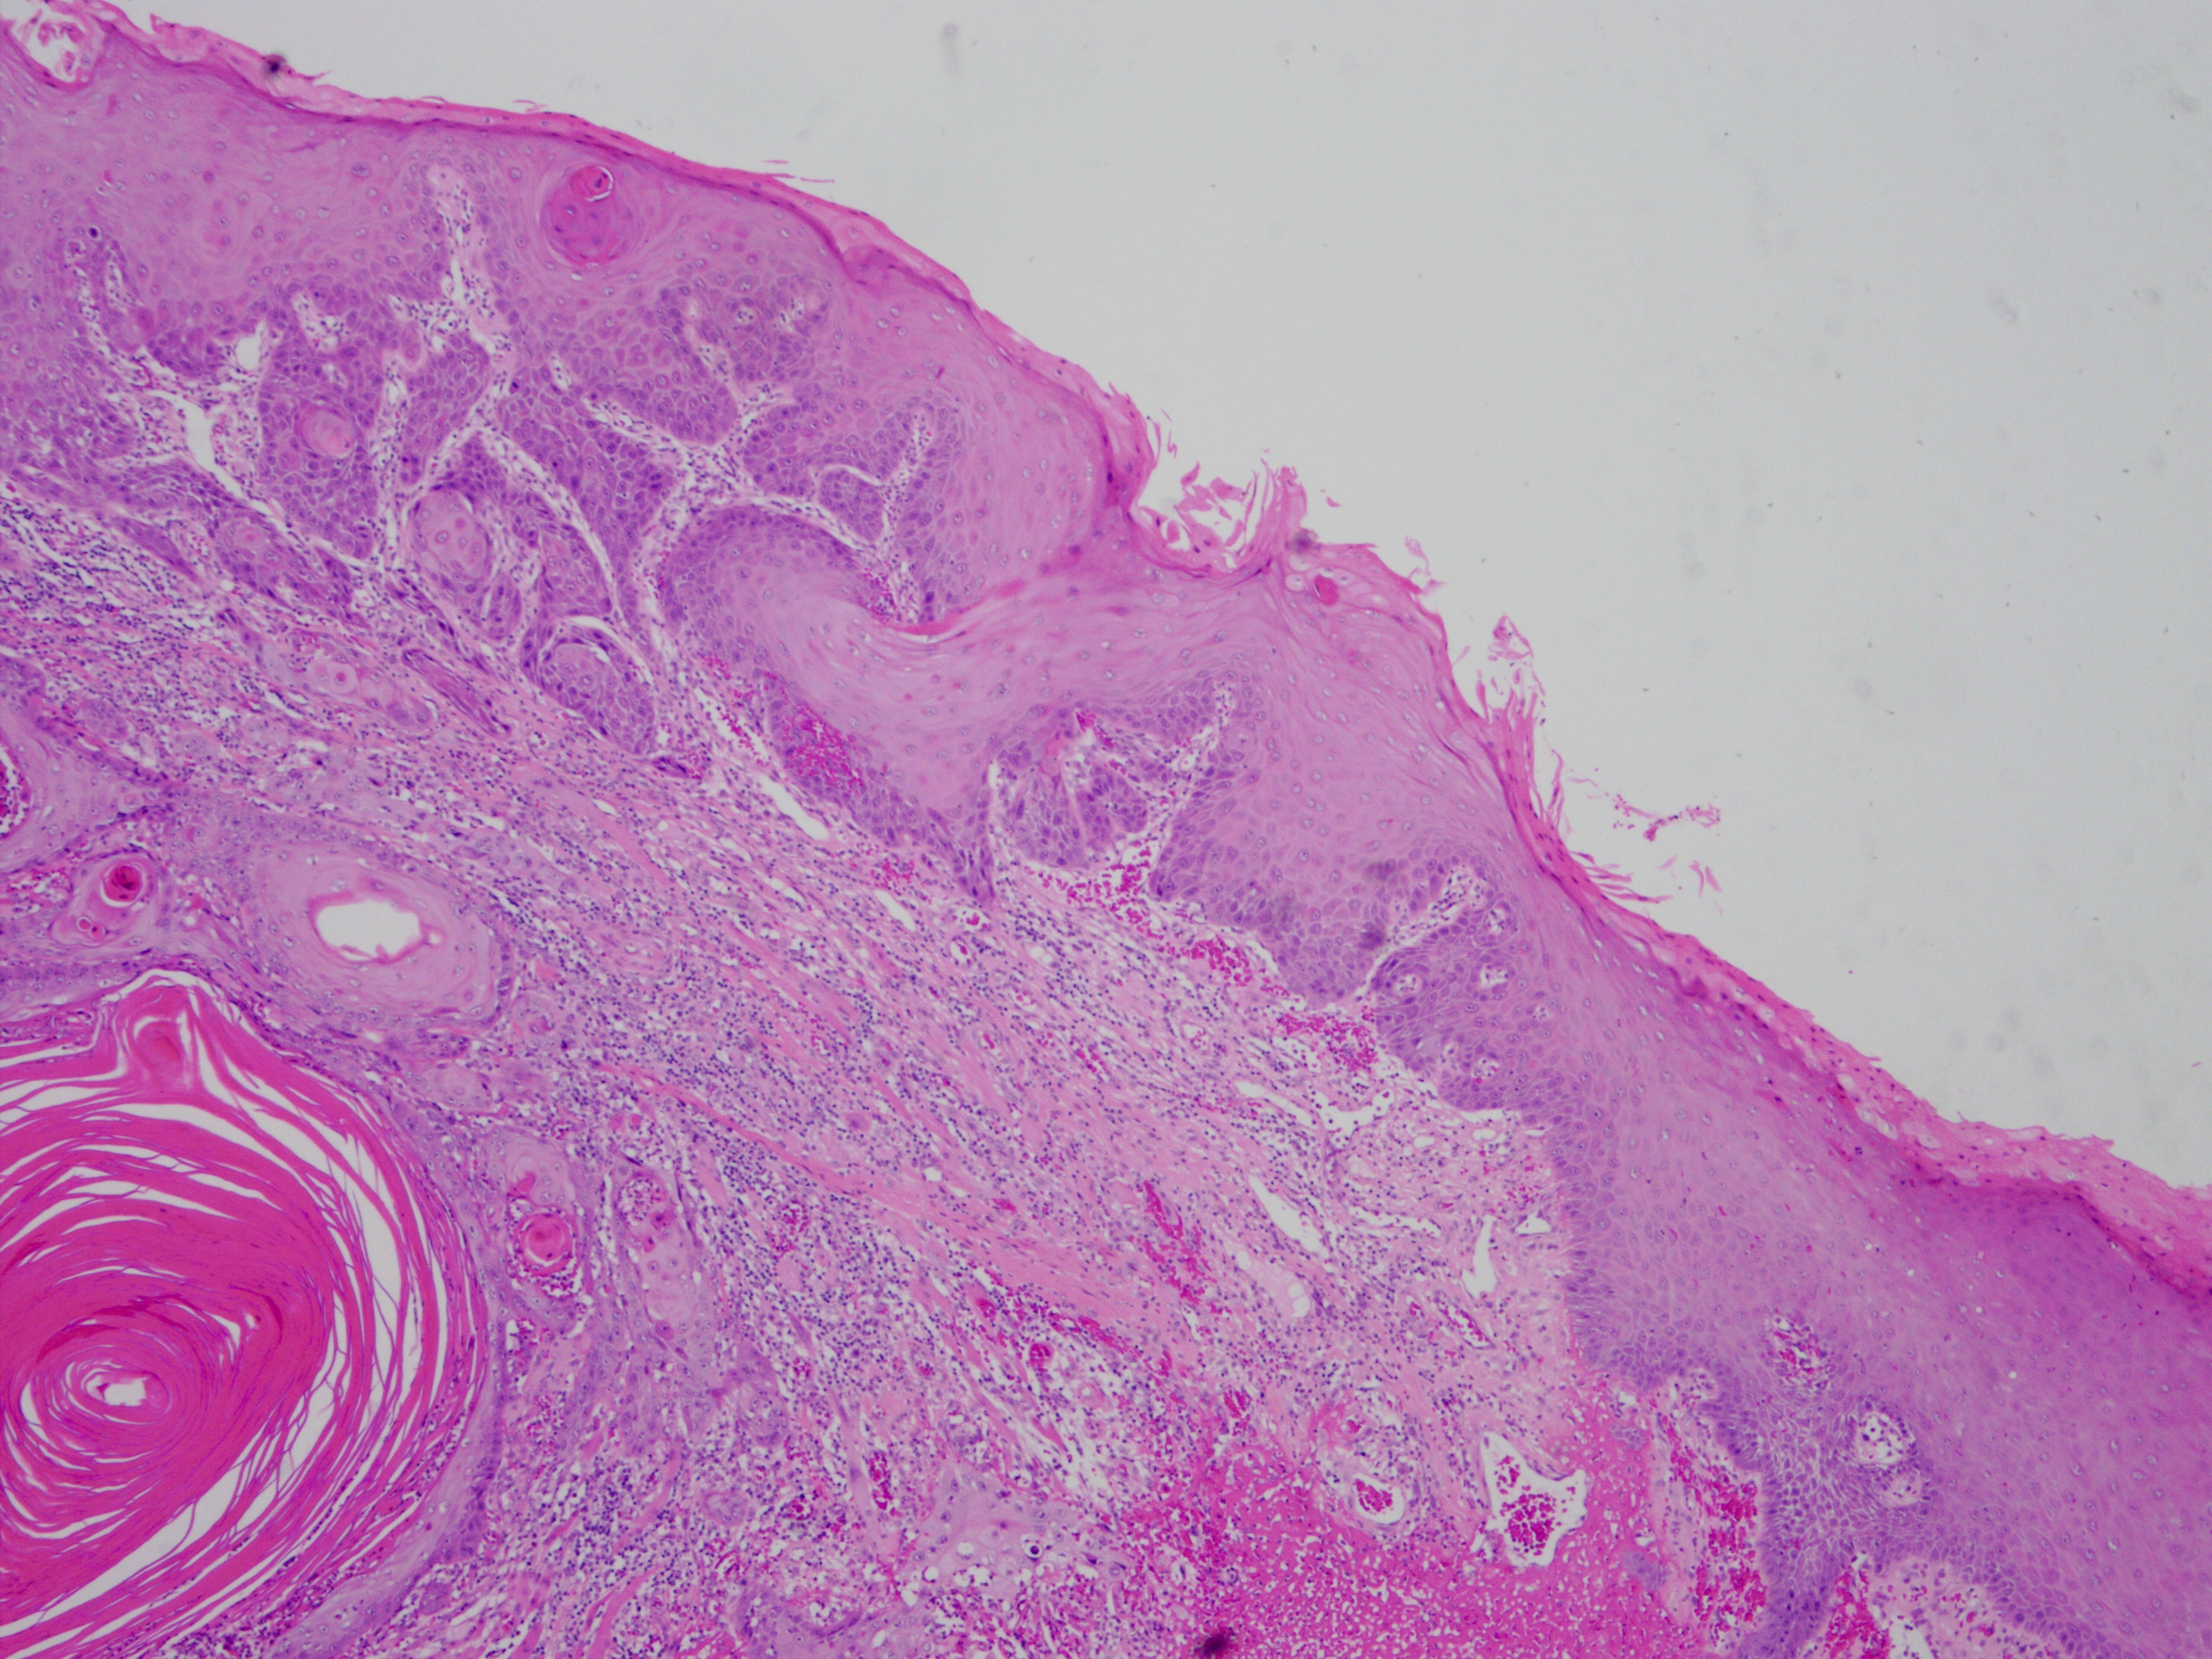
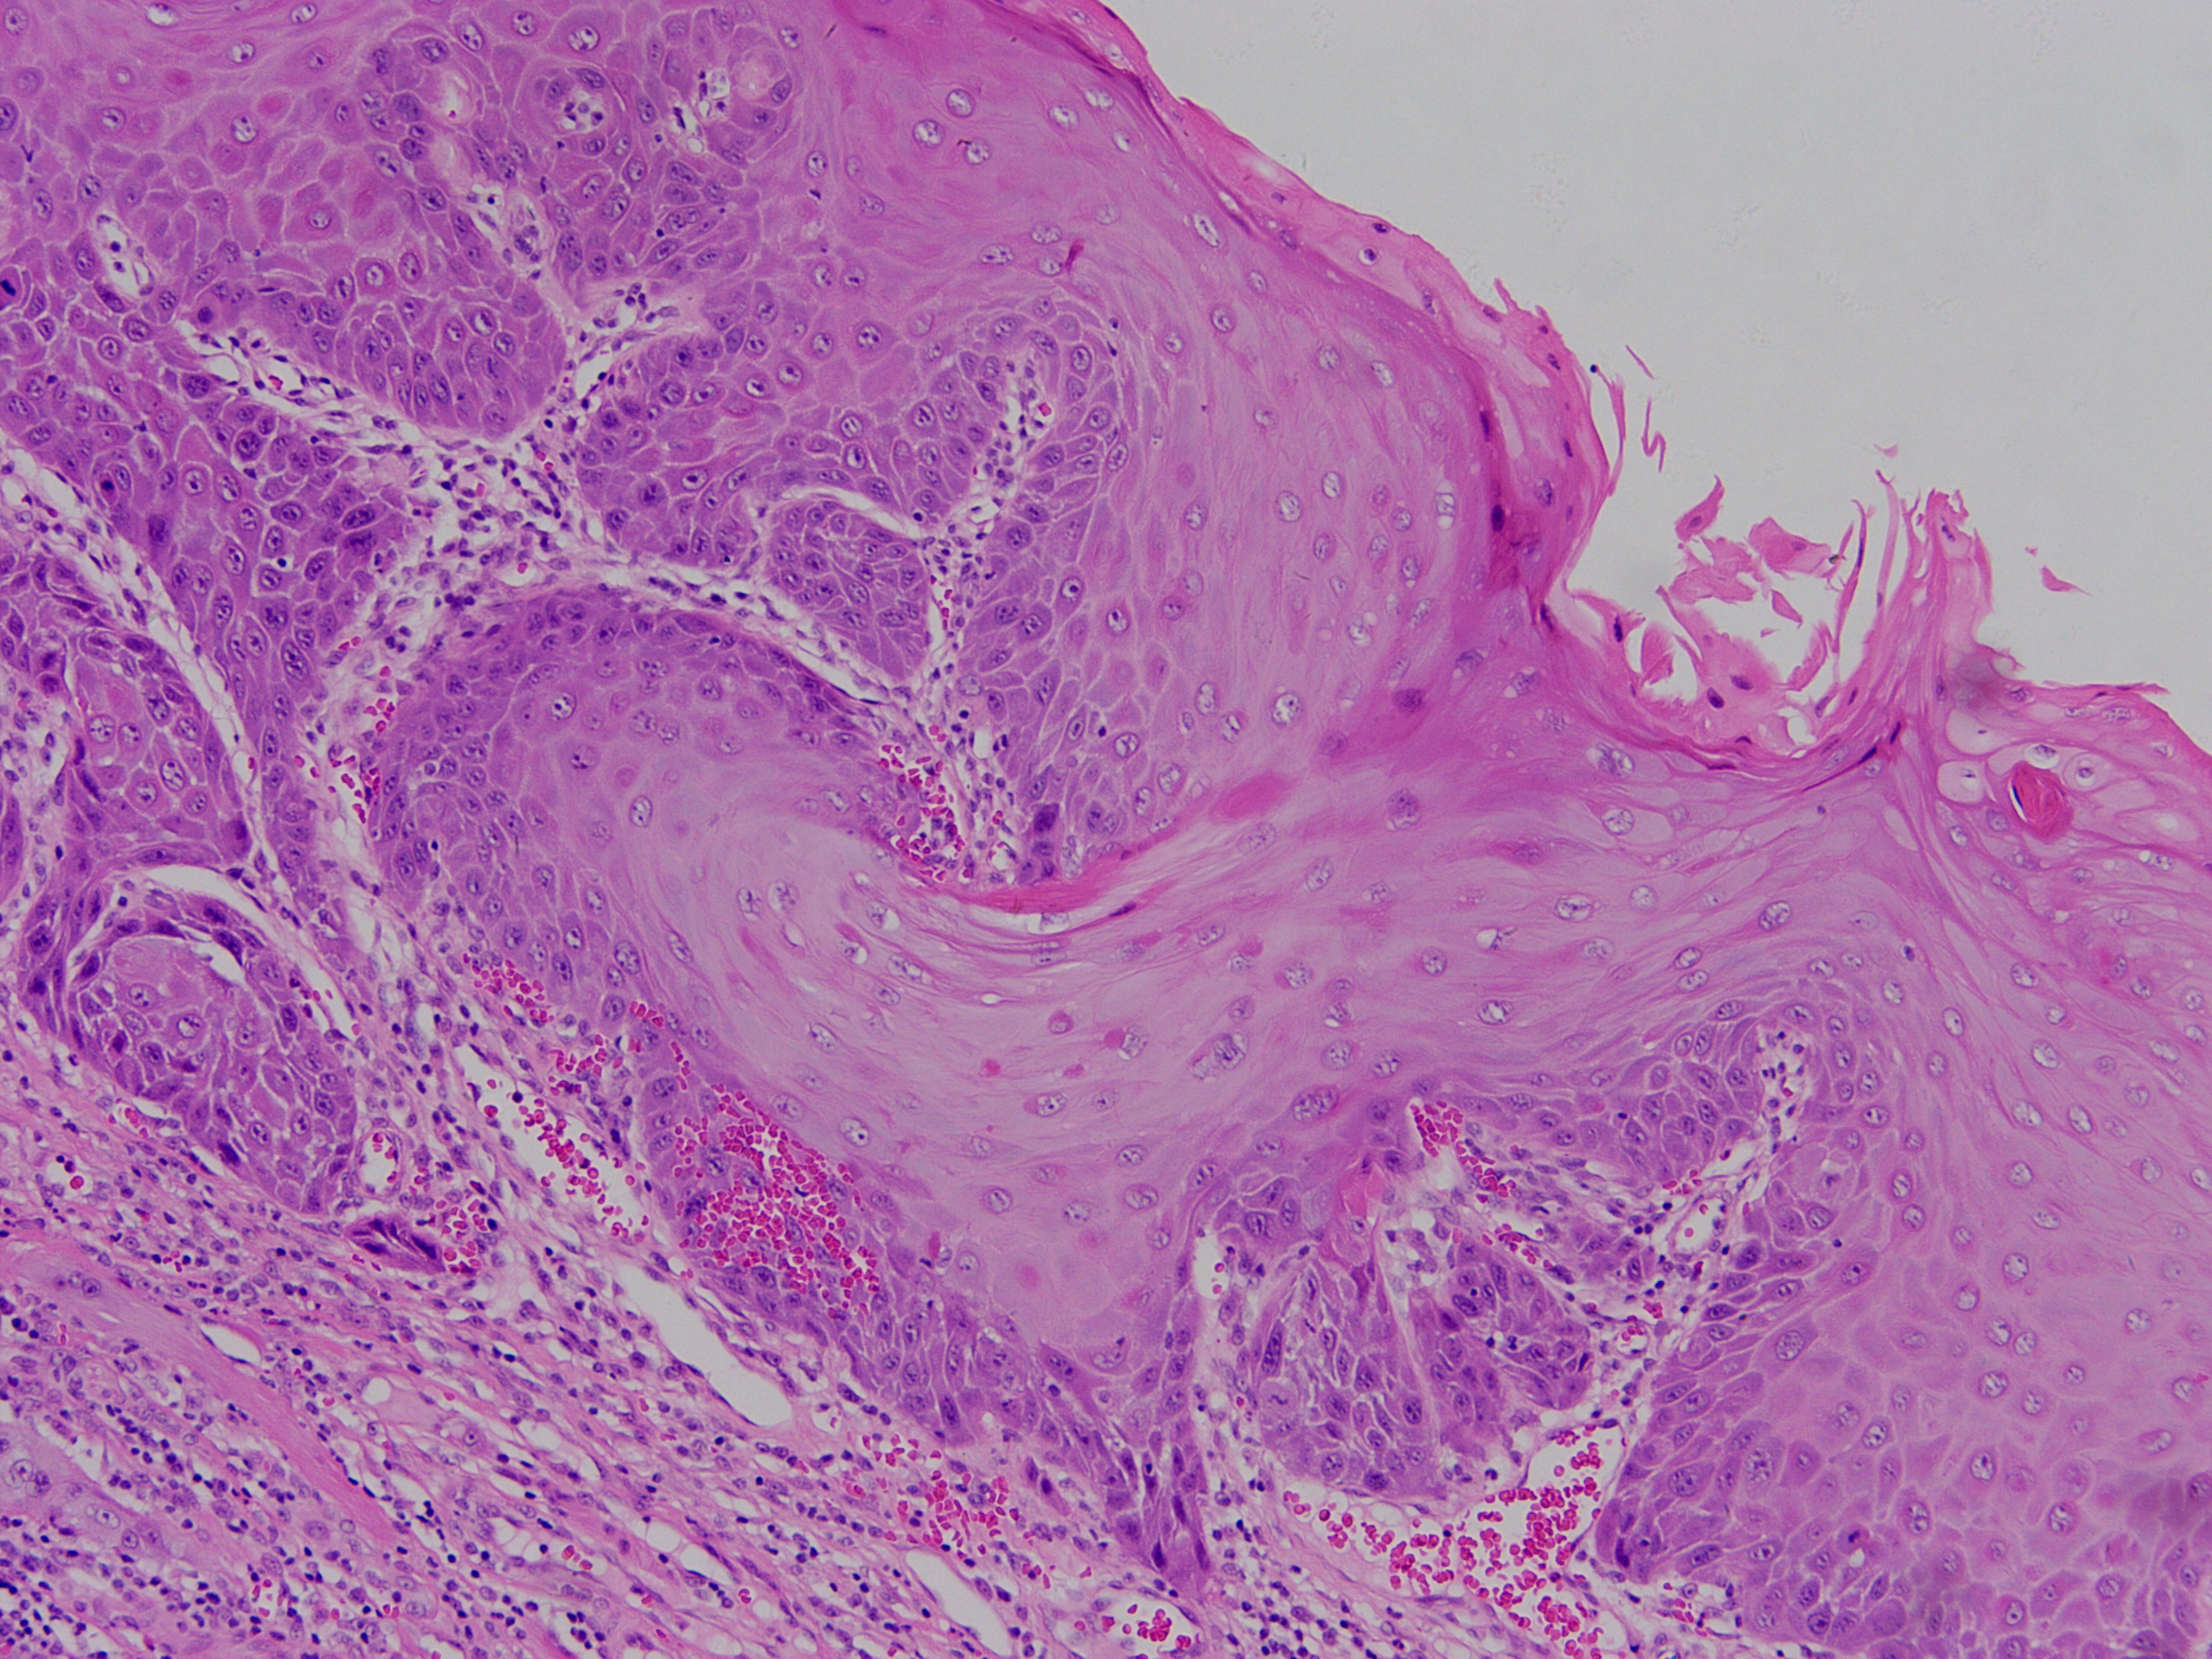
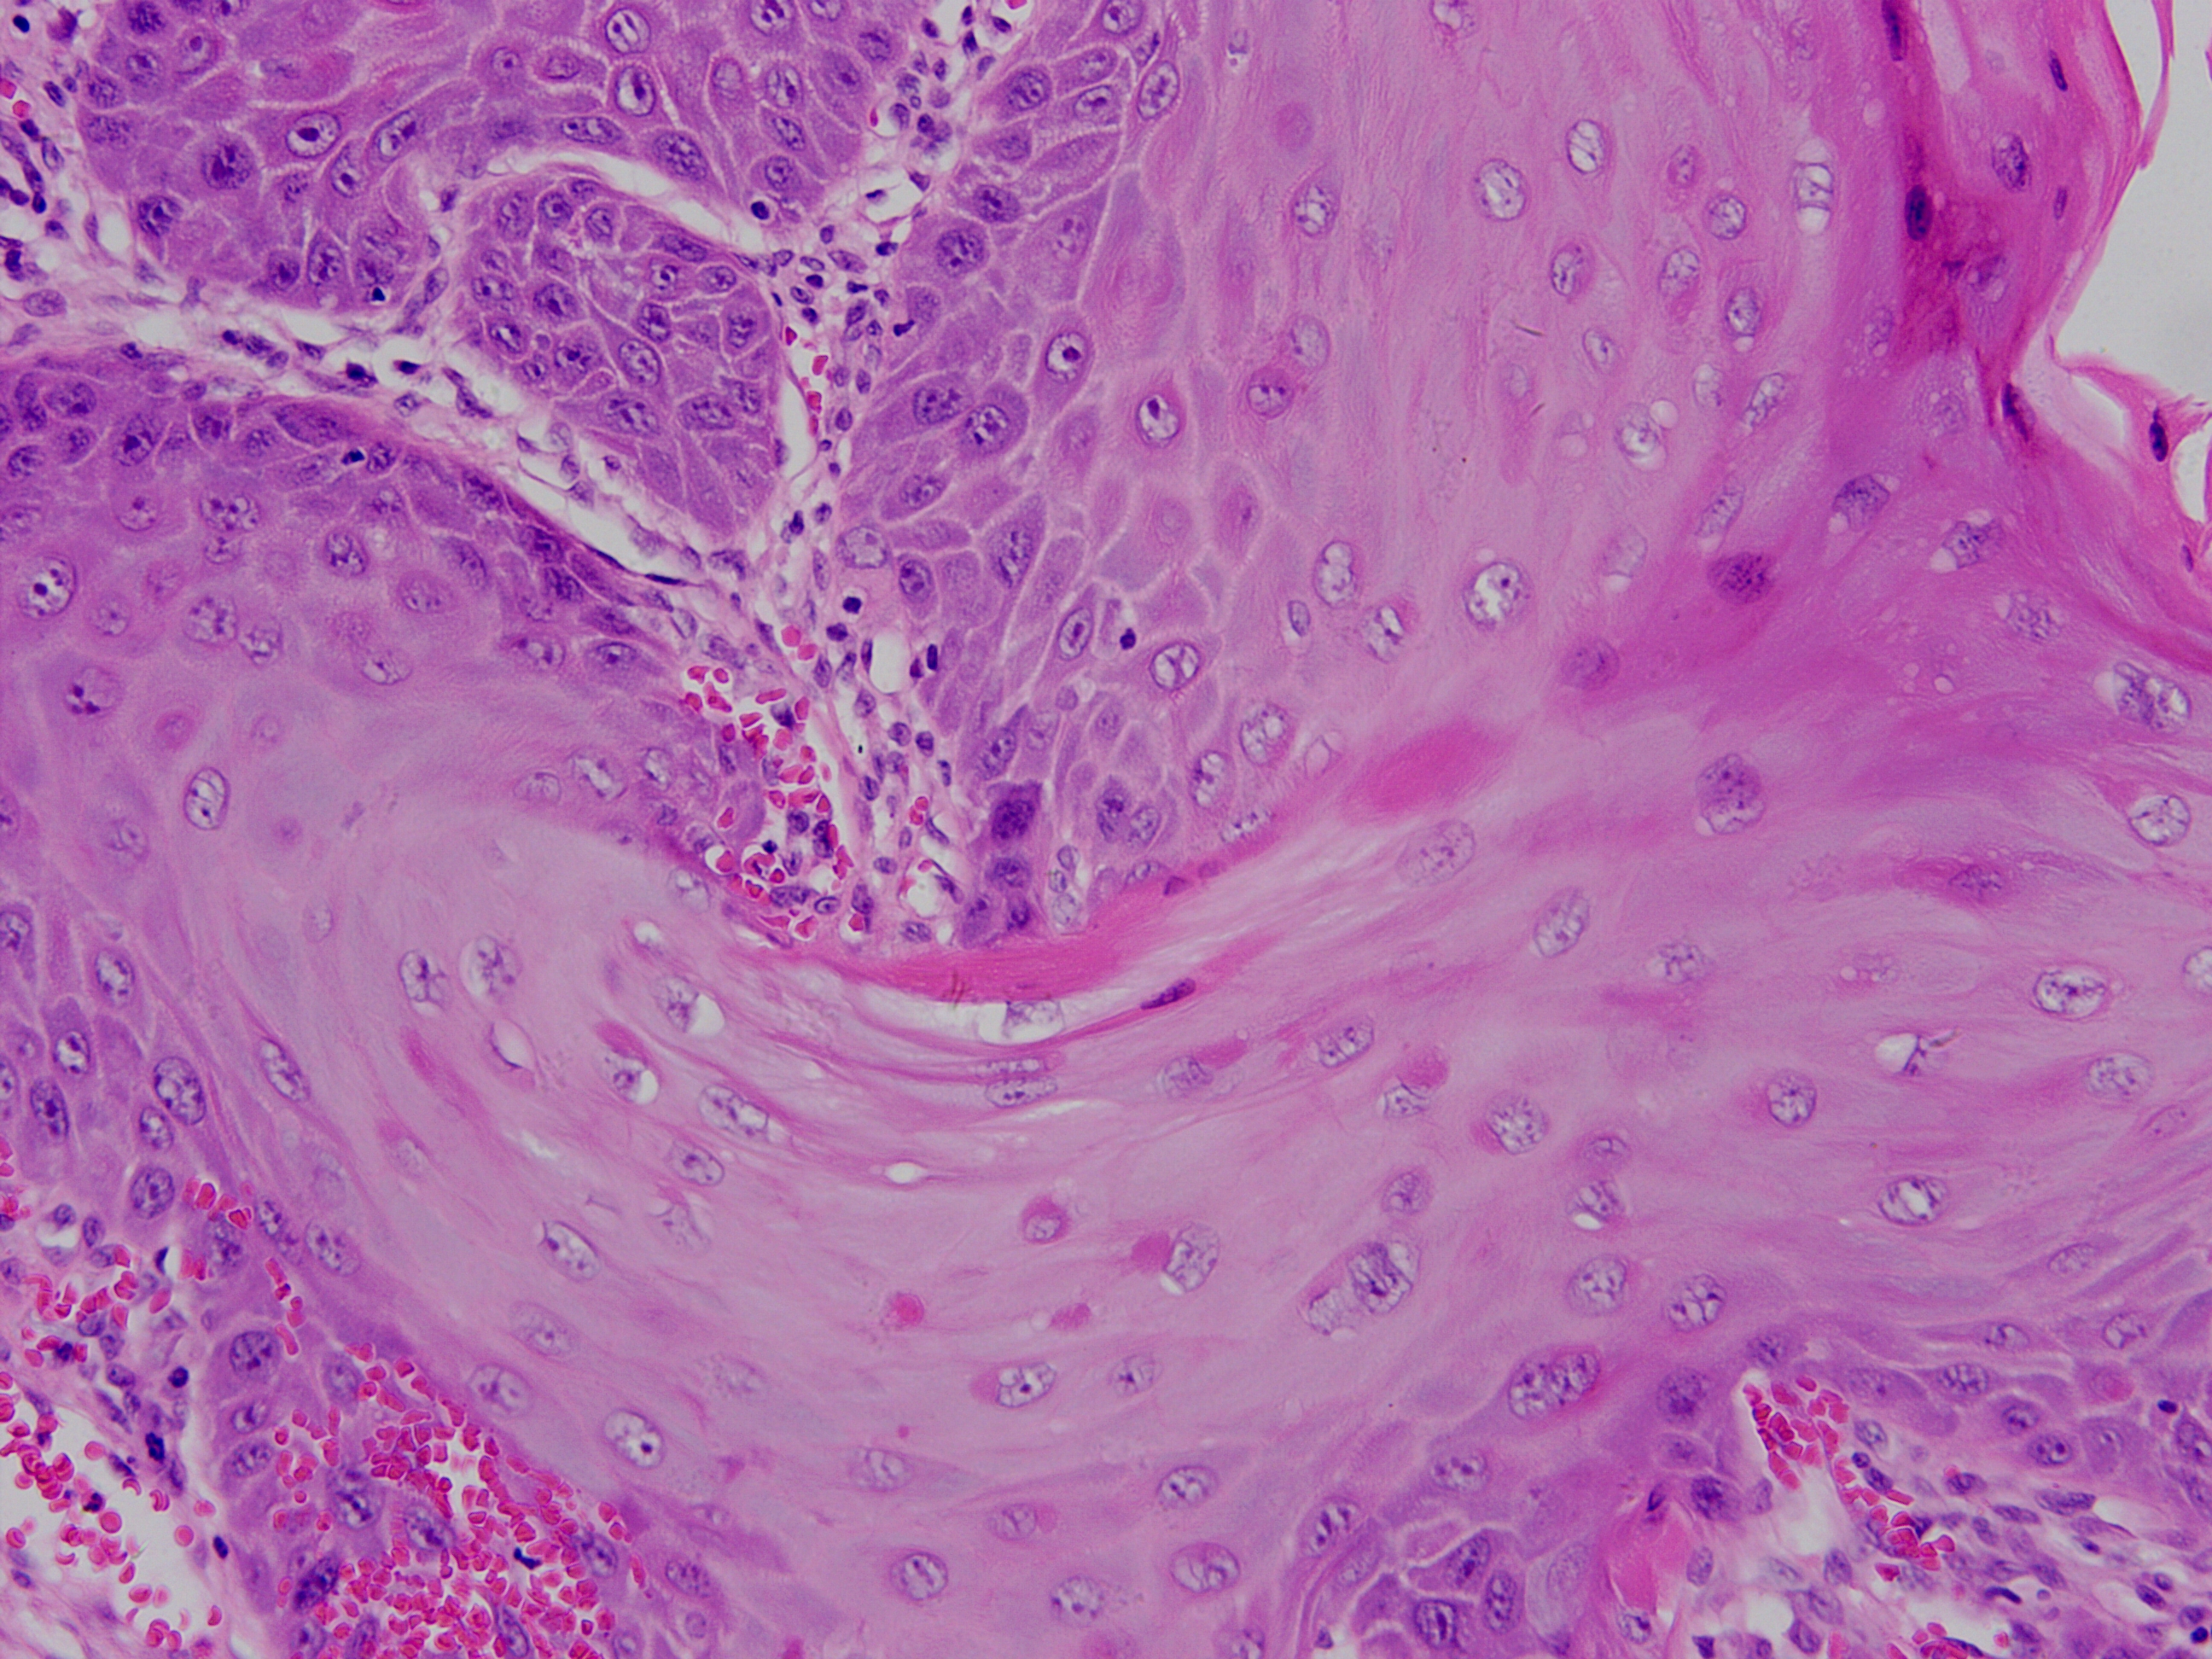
Histology of a lesion of the tongue (H&E). The pathologist photographed the lesion at ×40, ×100 and ×200, in that order.
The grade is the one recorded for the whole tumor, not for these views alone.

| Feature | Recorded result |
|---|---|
| Diagnosis | squamous cell carcinoma |
| Differentiation | well differentiated |